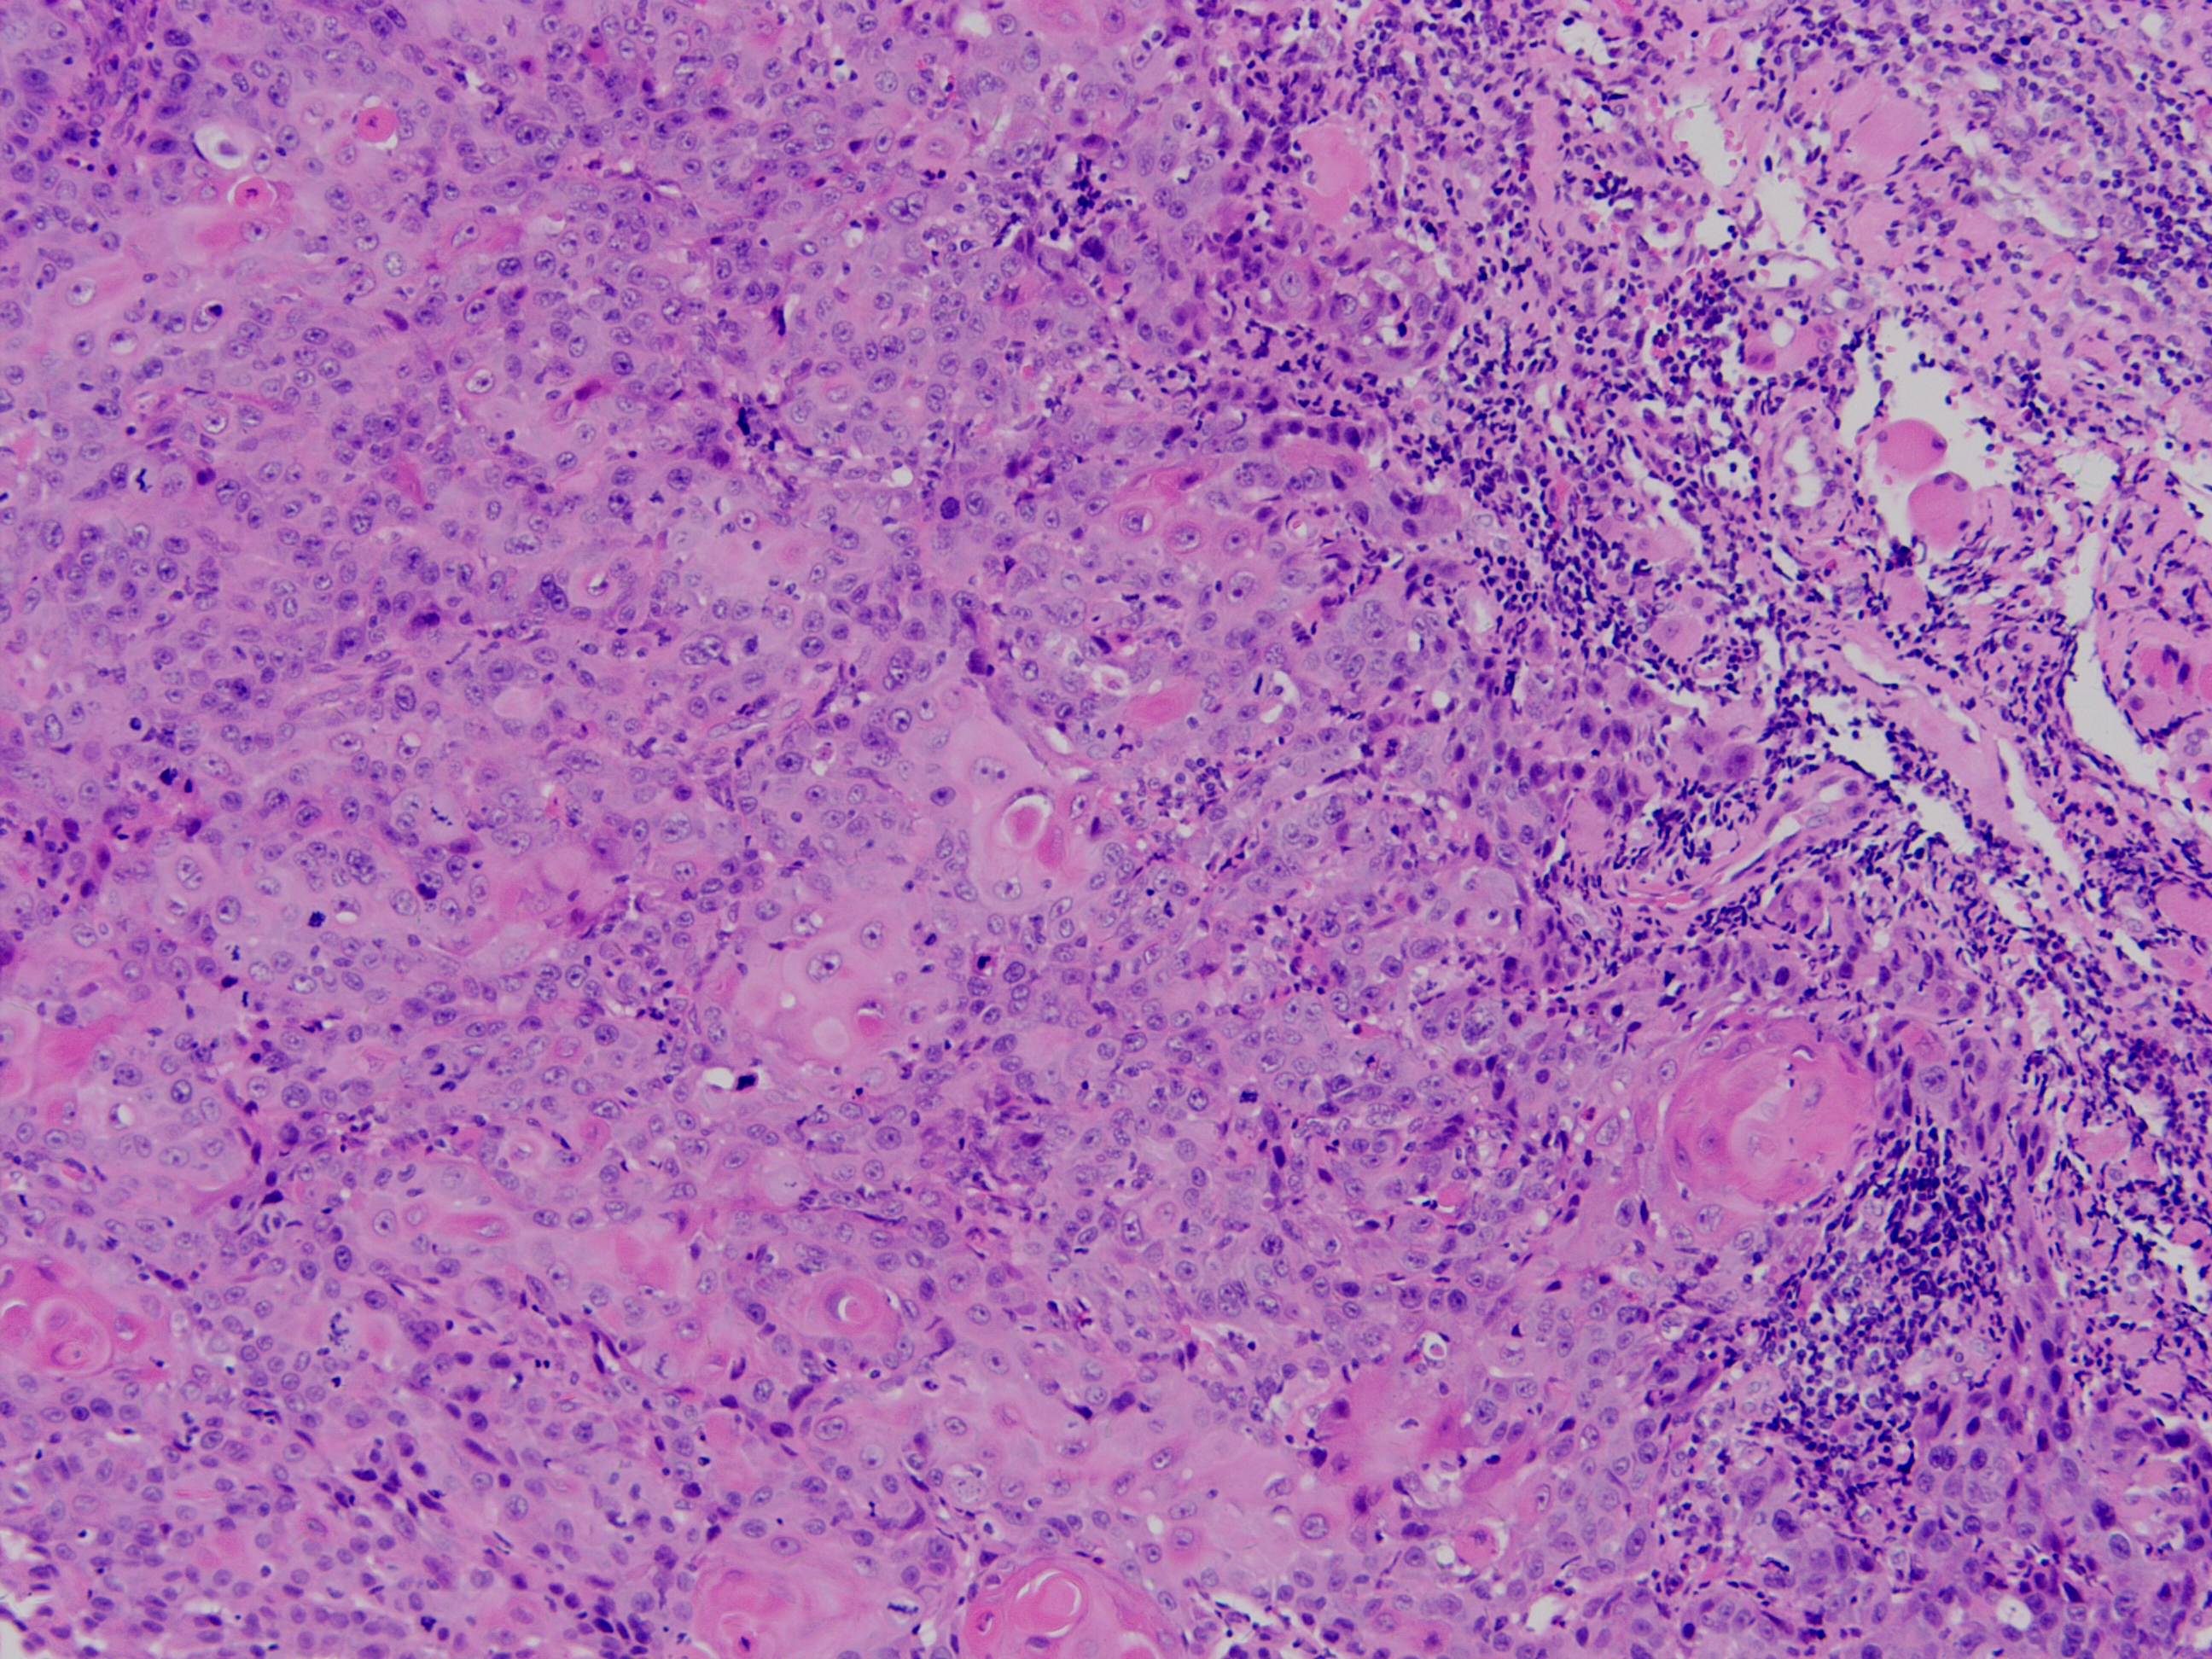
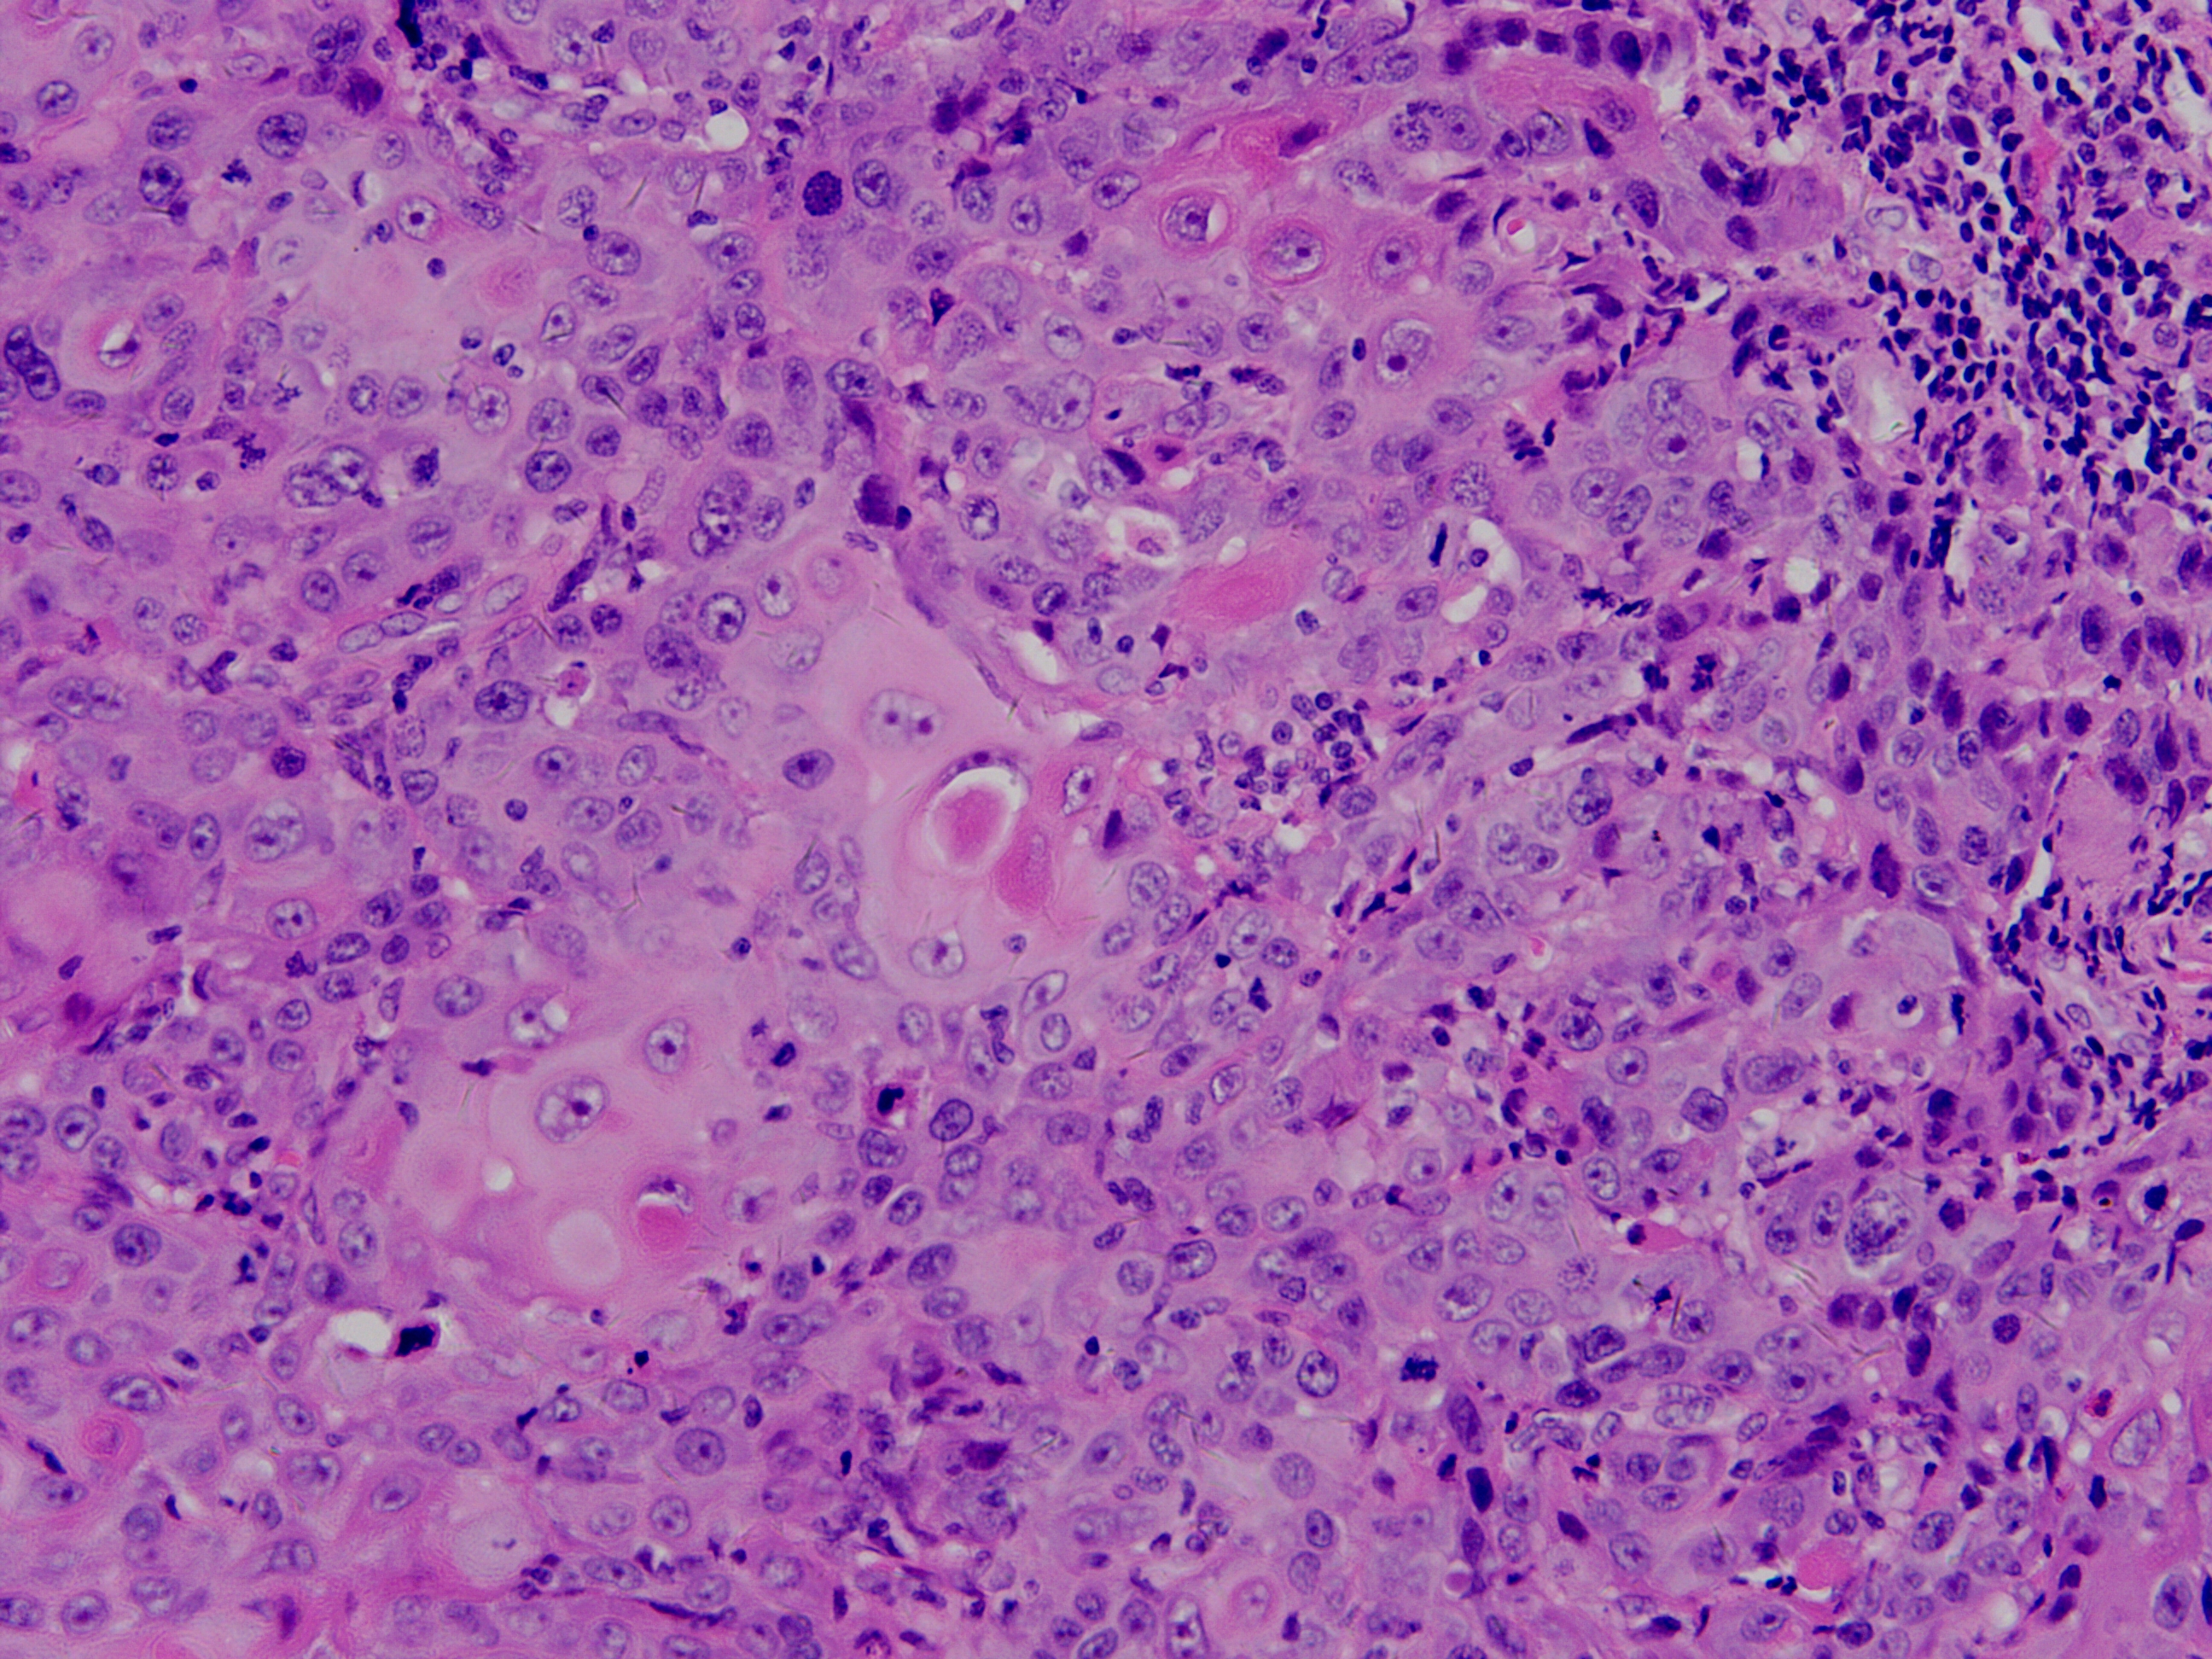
H&E section from the tongue showing the central part of the tumor.
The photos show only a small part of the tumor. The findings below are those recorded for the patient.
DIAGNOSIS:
Squamous cell carcinoma, moderately differentiated.
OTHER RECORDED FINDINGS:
Recorded findings include regional lymph node metastasis. There is no record of intravascular tumor emboli or perineural invasion (PNI). The surgical margin was clear of tumor.